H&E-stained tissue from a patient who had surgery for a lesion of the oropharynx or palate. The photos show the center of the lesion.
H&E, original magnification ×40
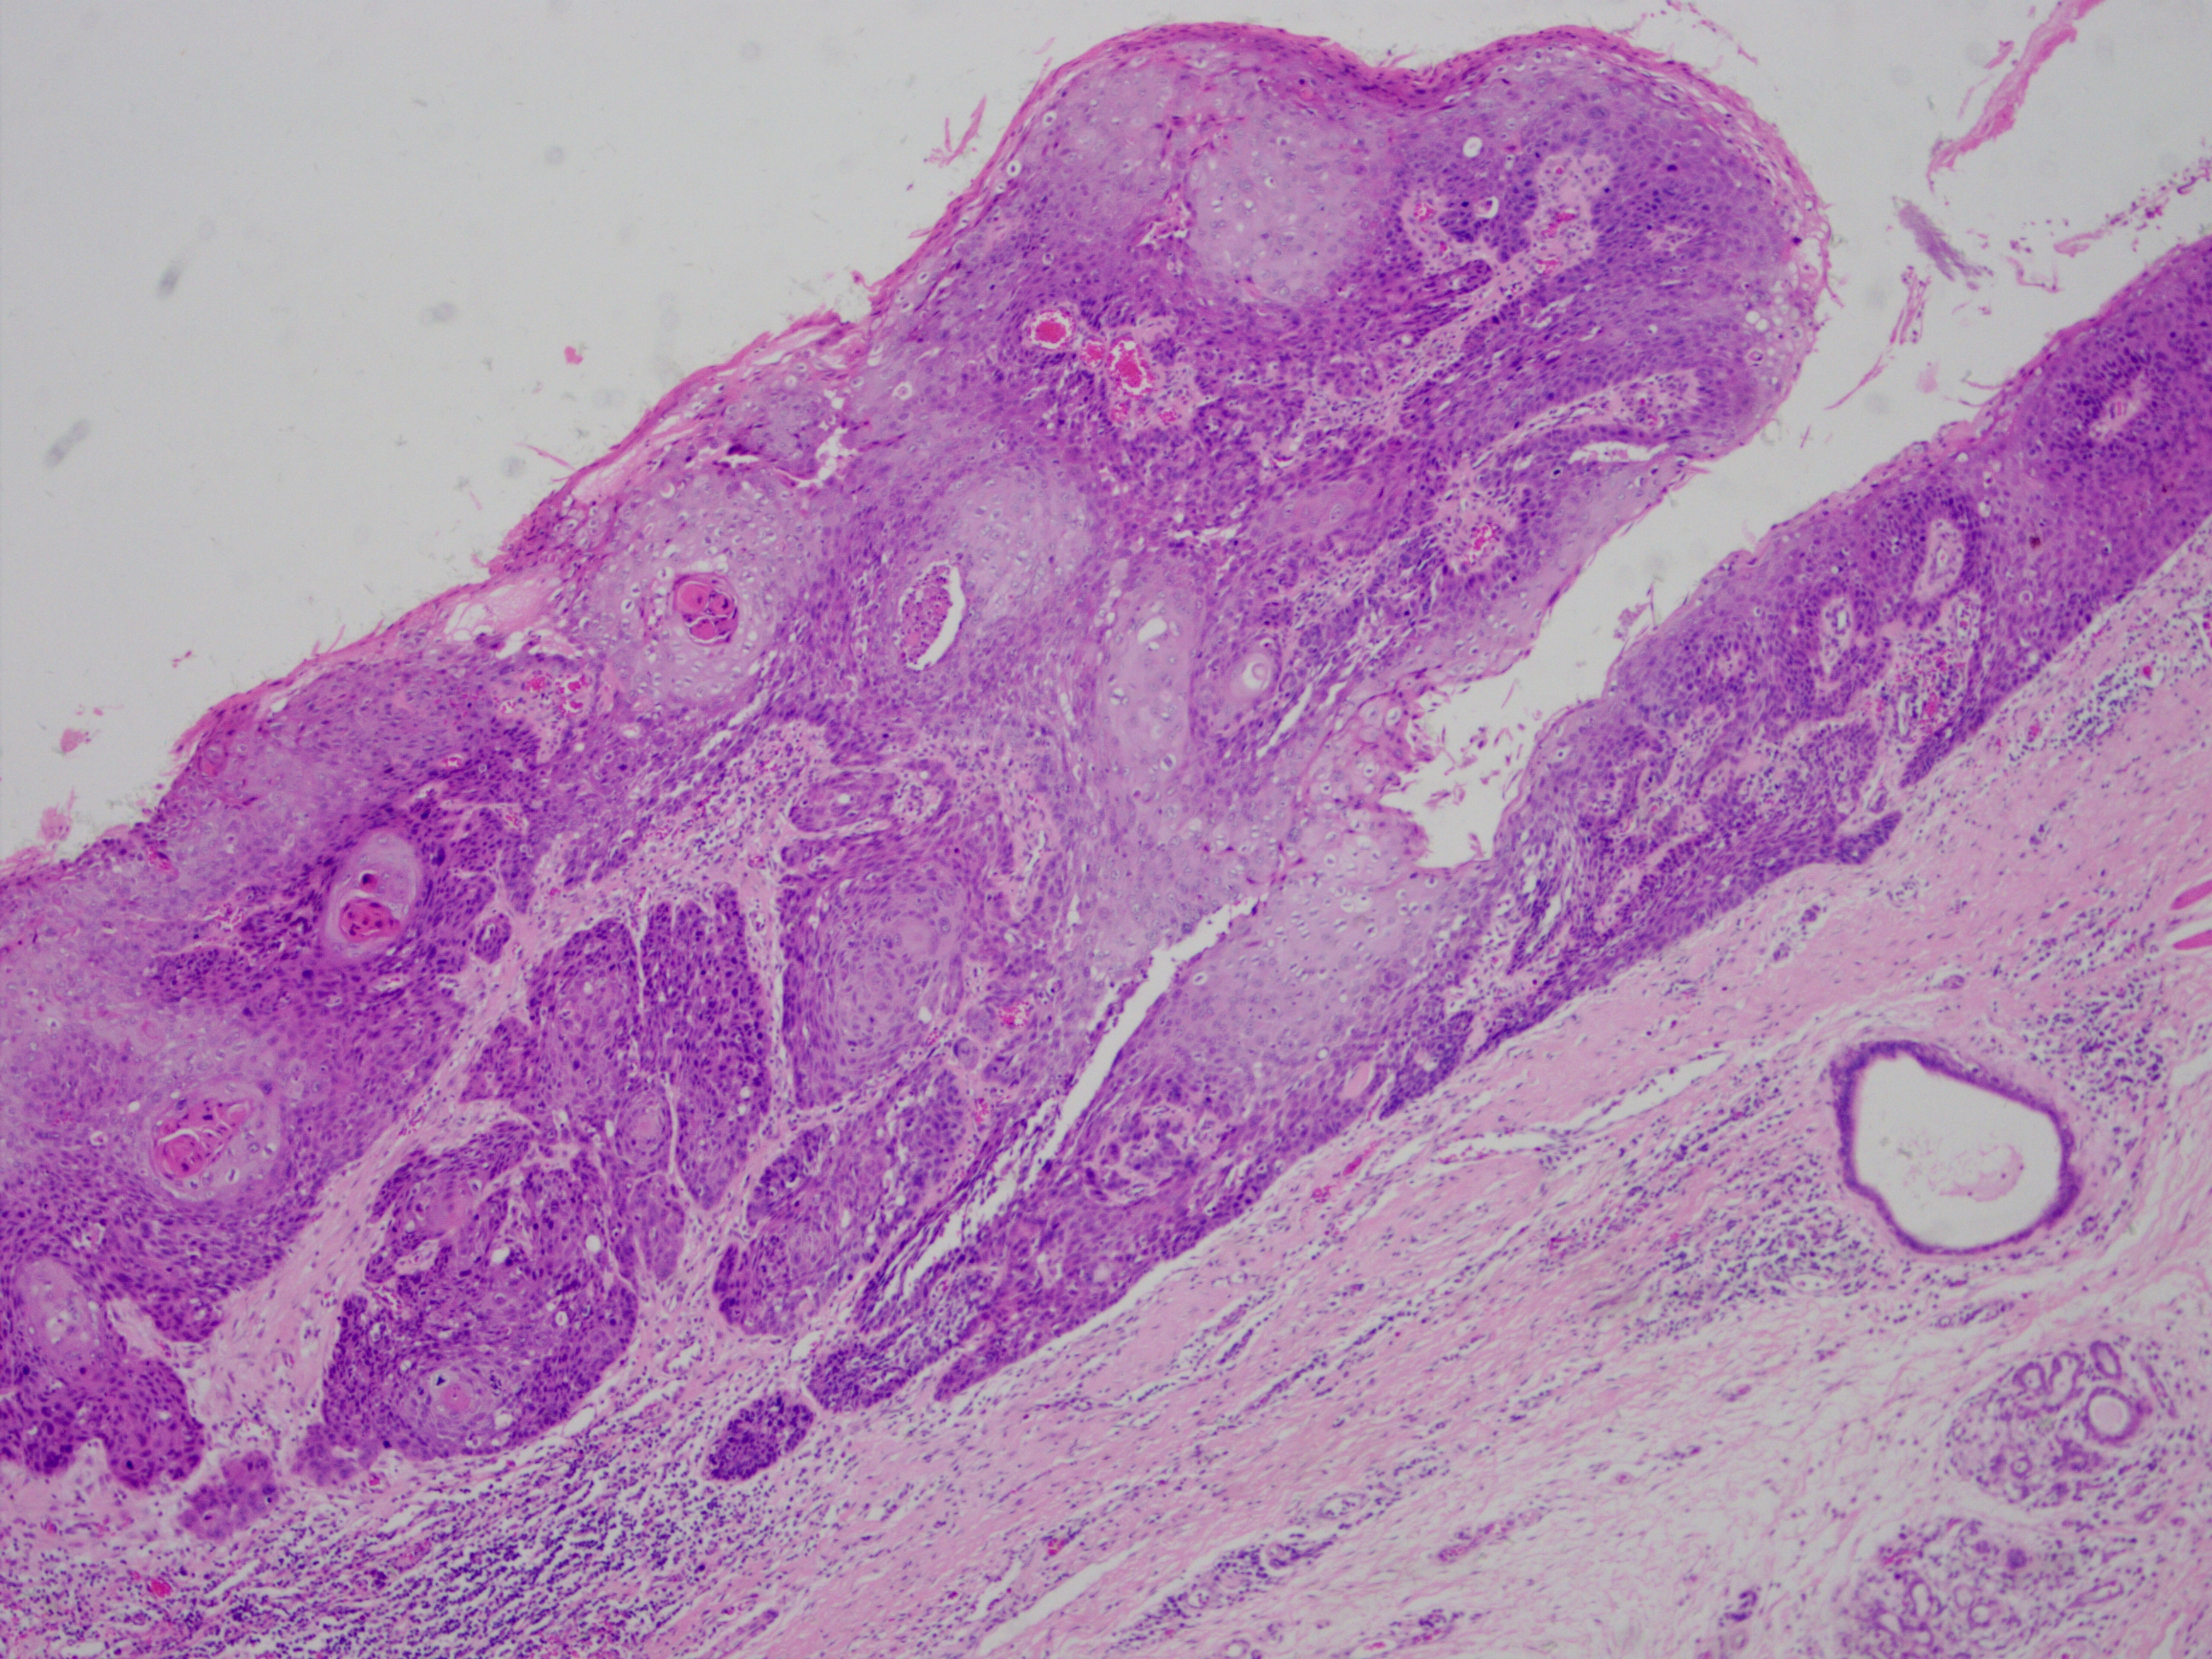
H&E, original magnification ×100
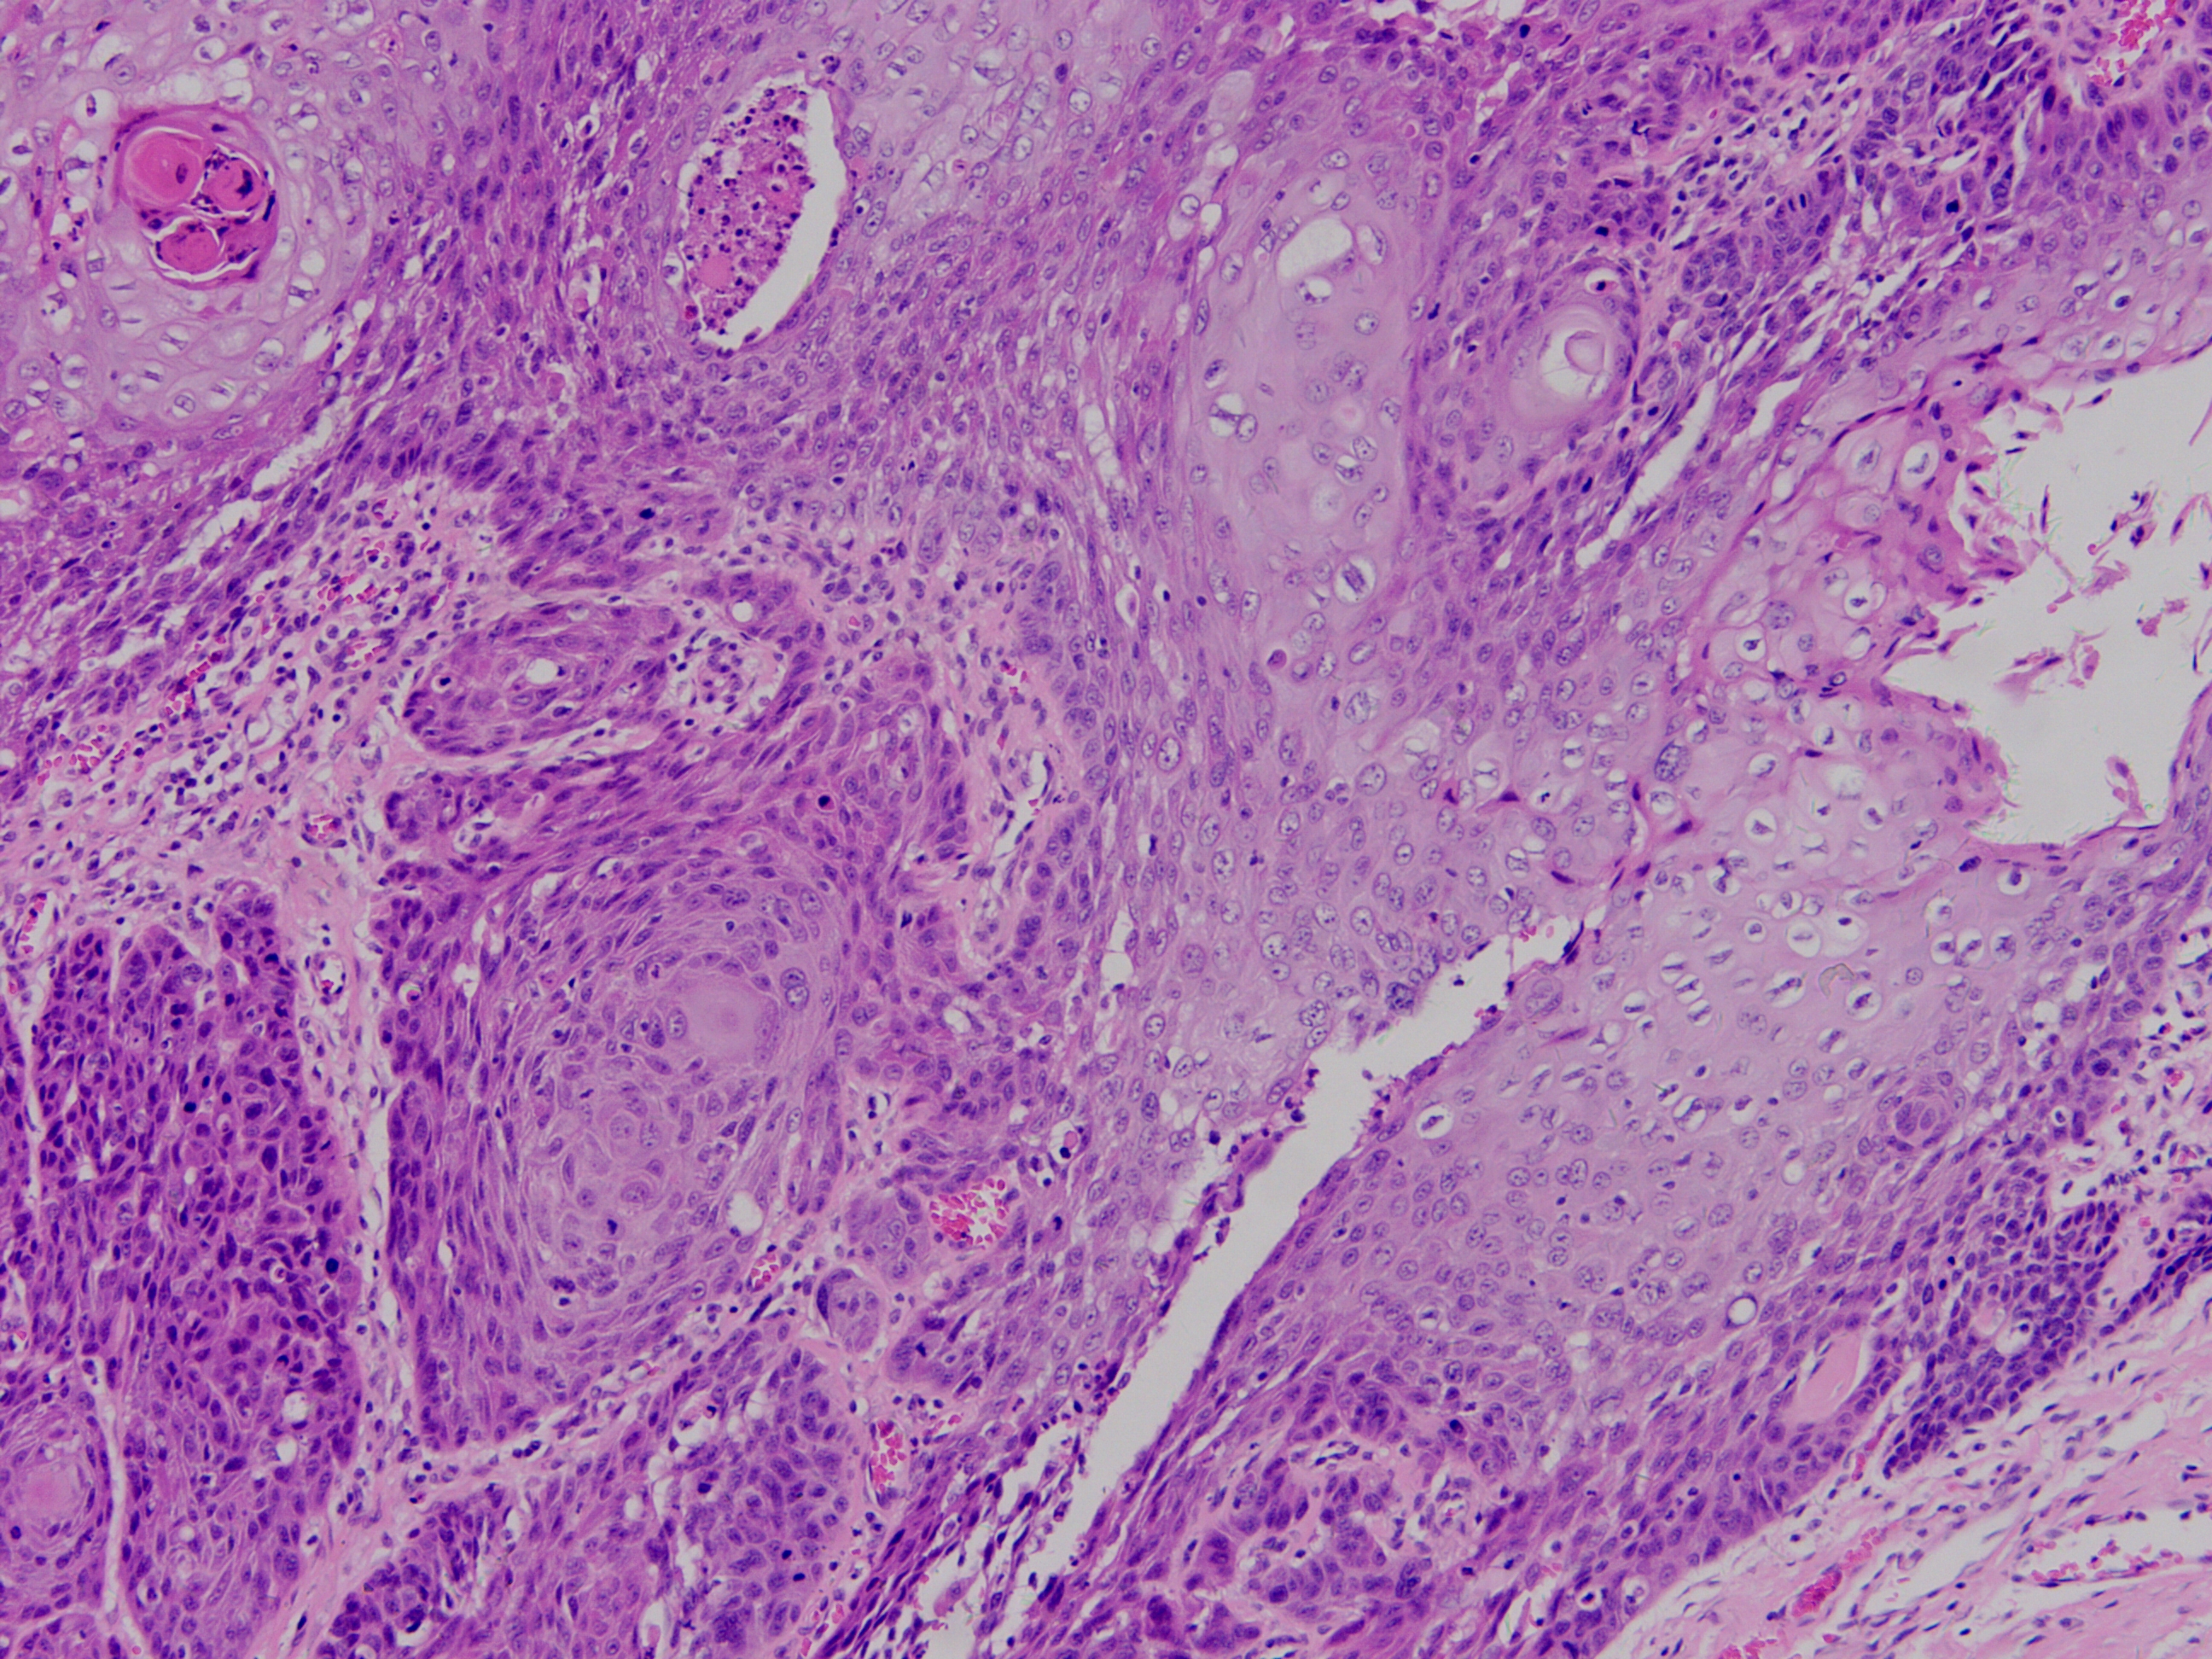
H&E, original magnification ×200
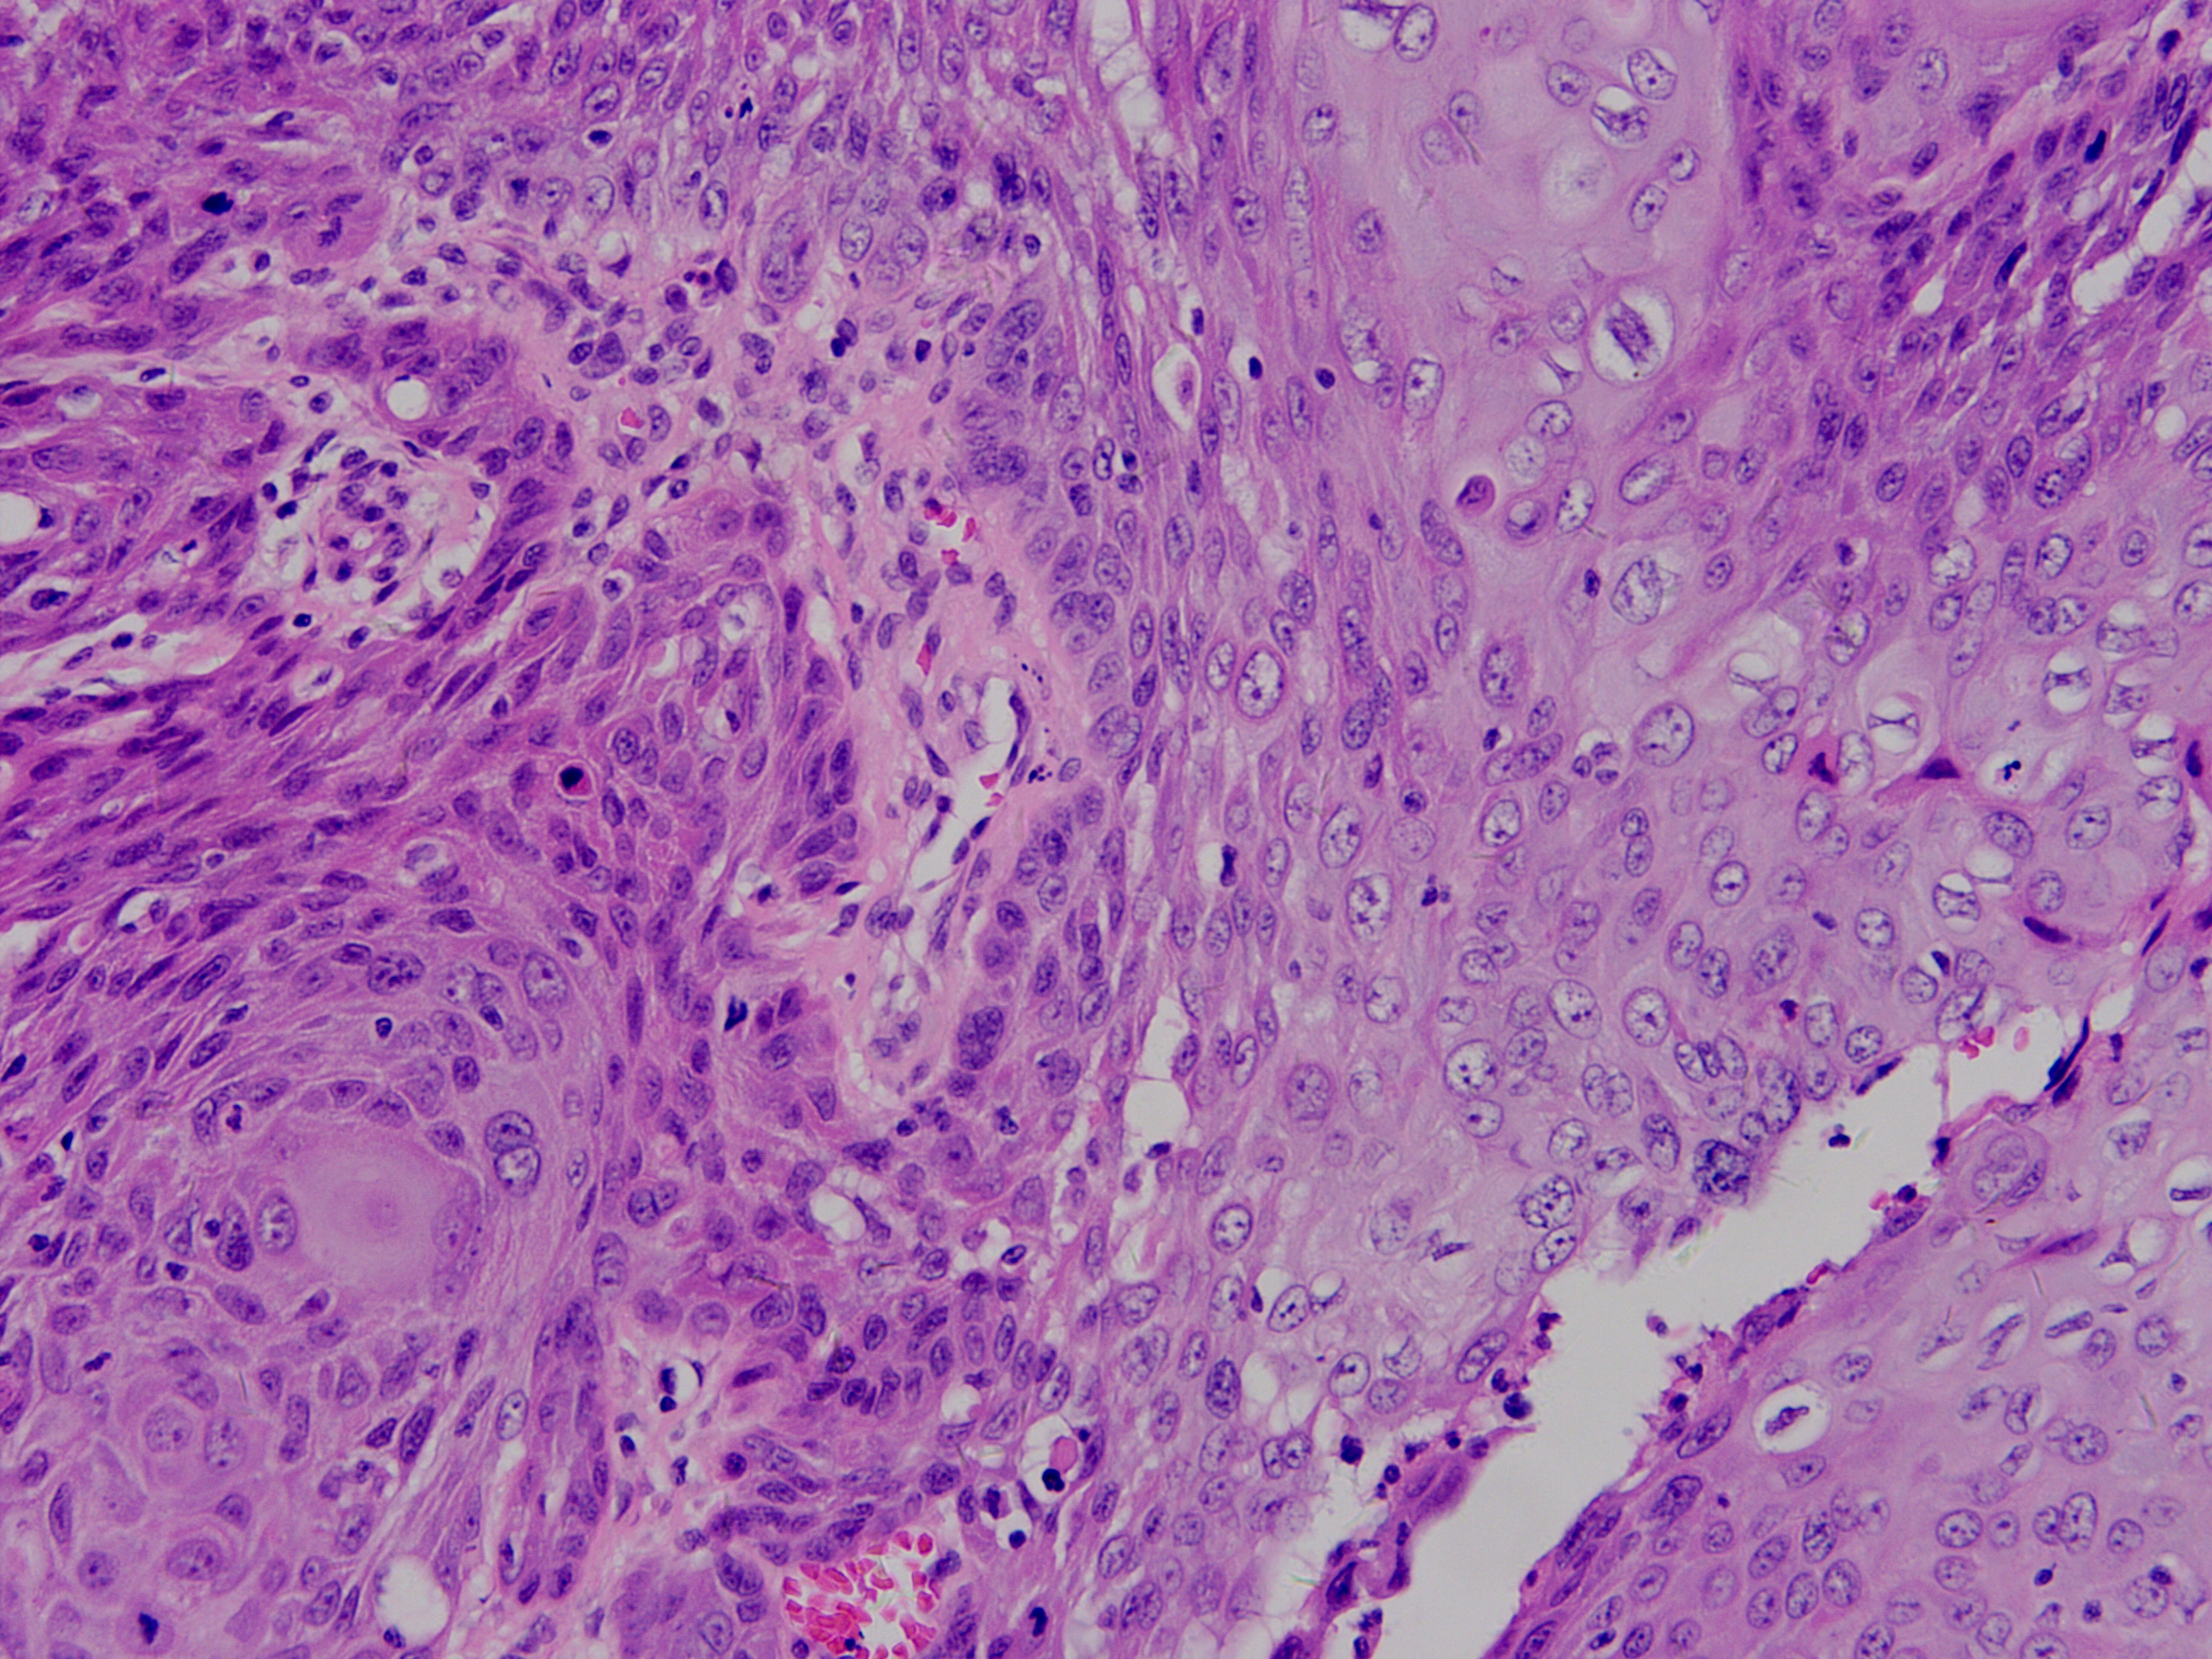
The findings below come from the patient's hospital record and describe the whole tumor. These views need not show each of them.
The tumor was diagnosed as squamous cell carcinoma, well differentiated. The record does not list intravascular tumor emboli, perineural invasion or lymph node metastasis. The record gives the surgical margin as negative.